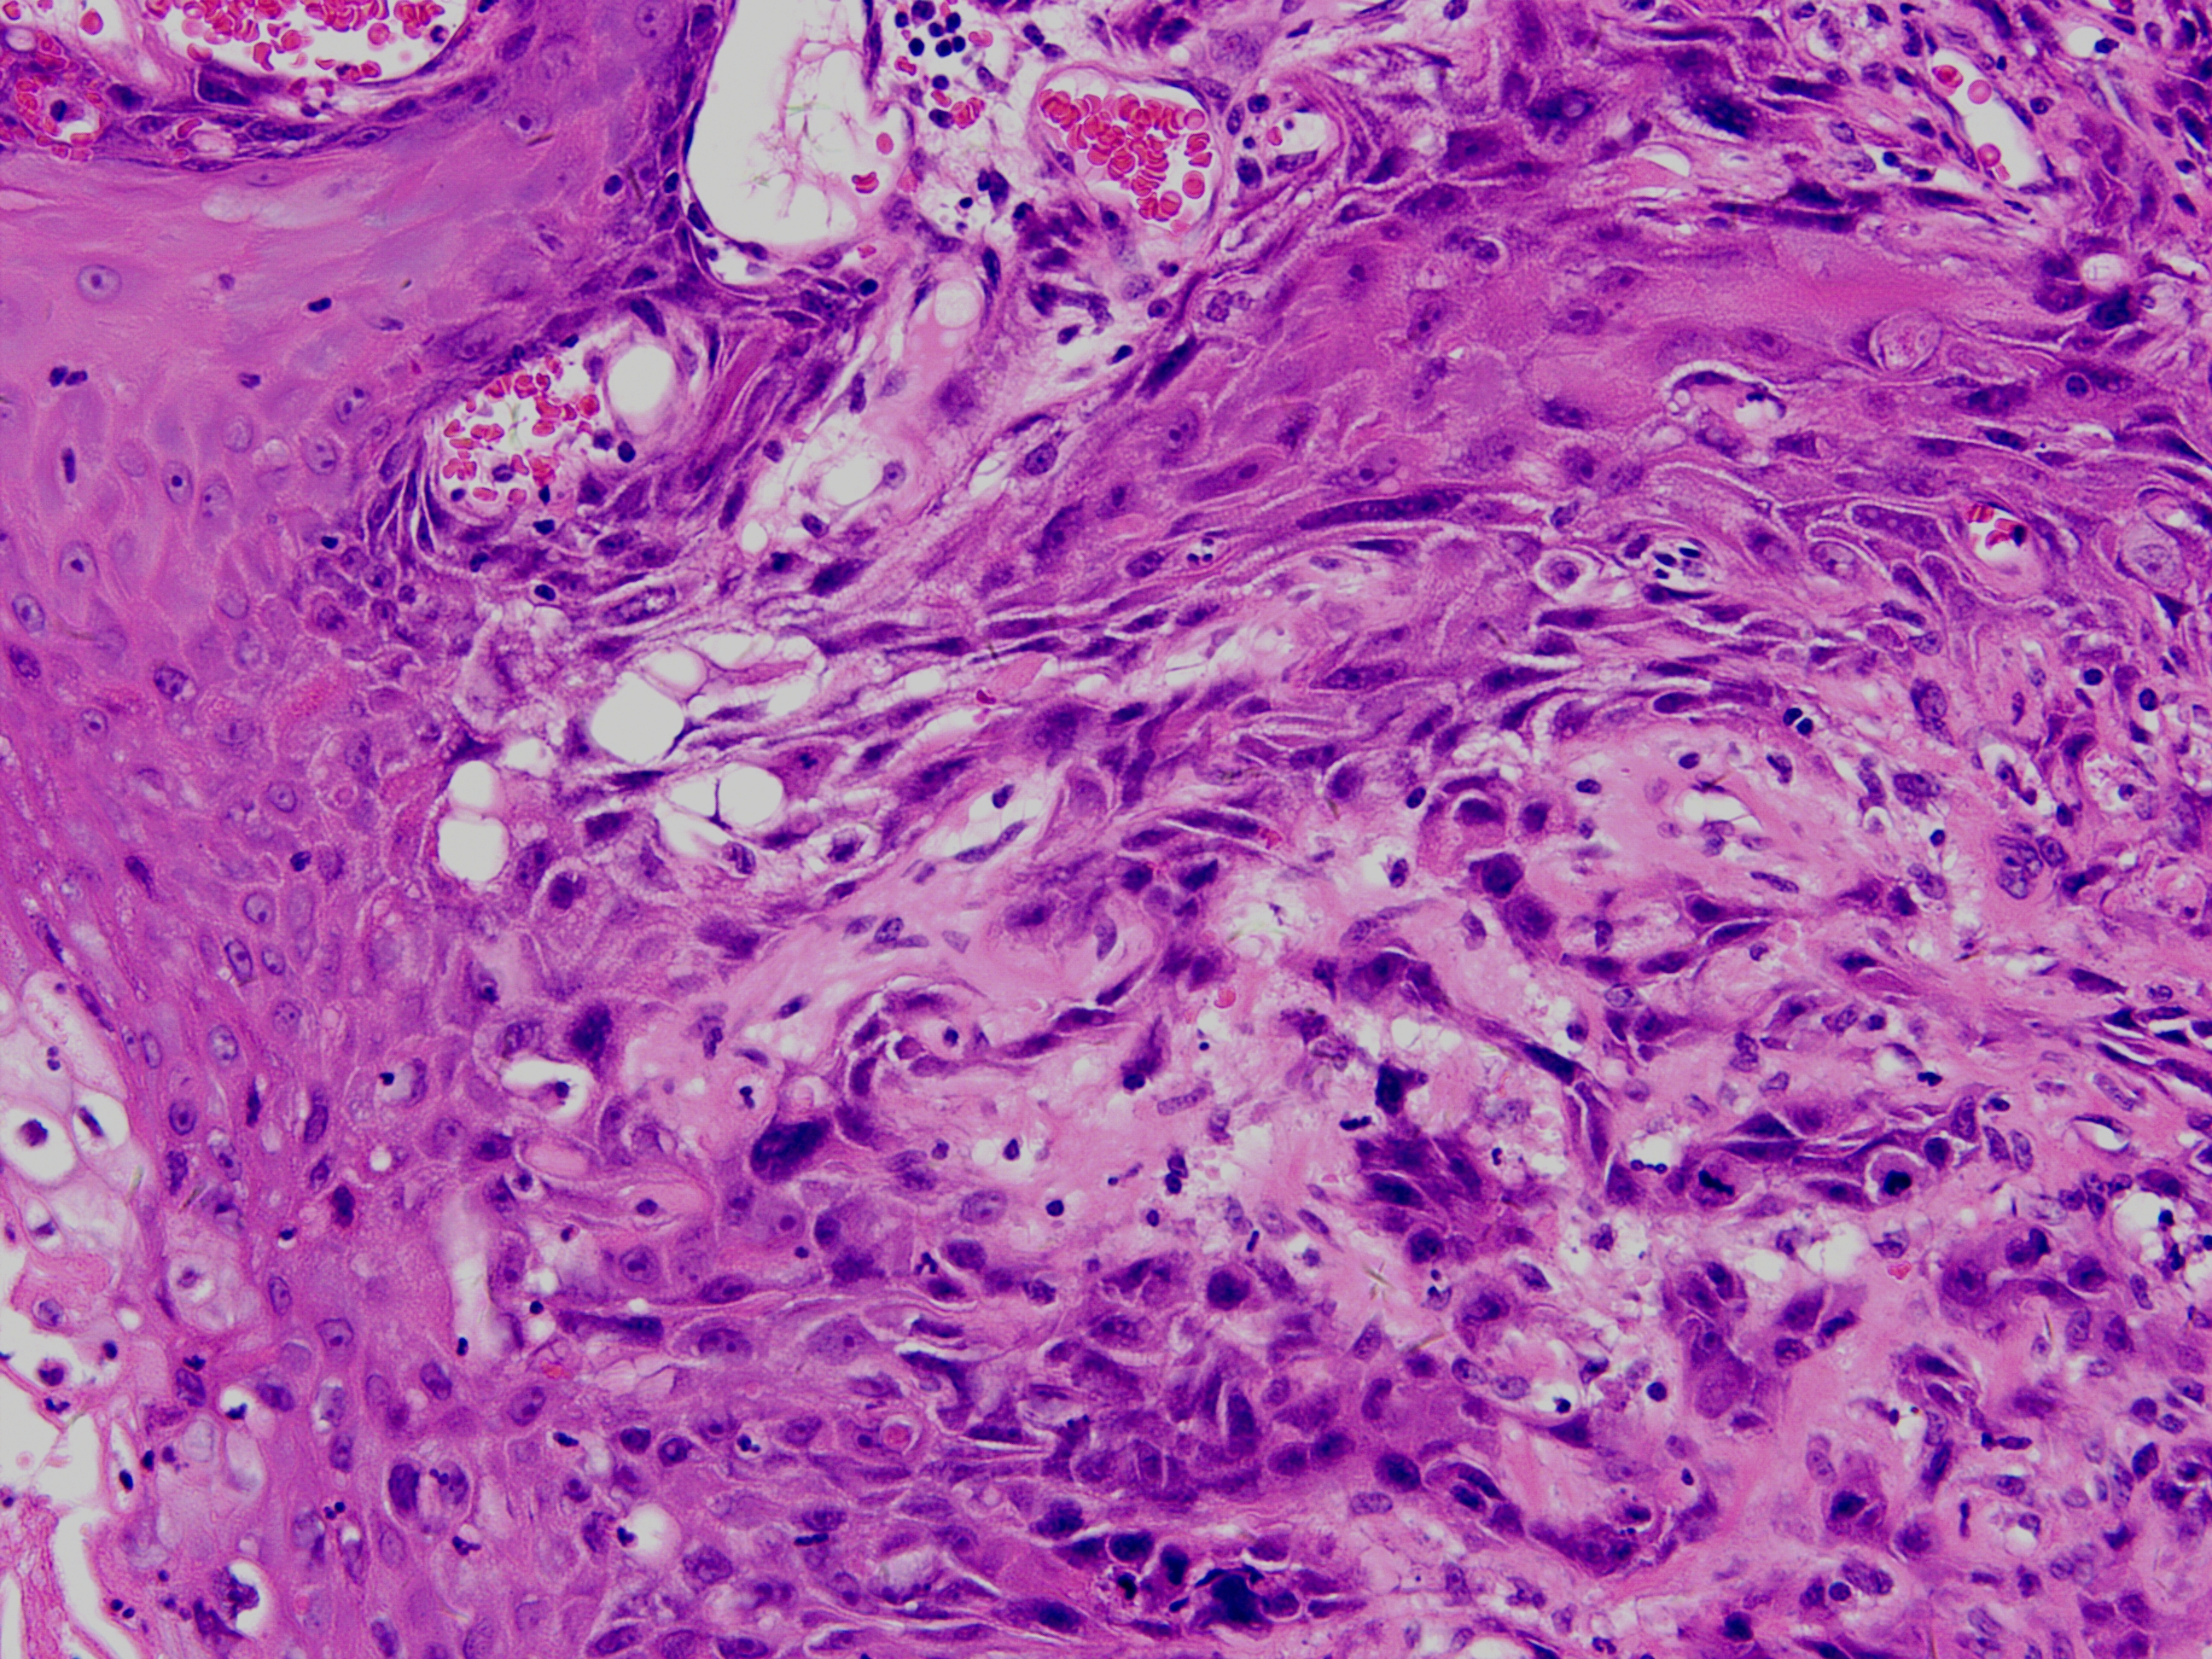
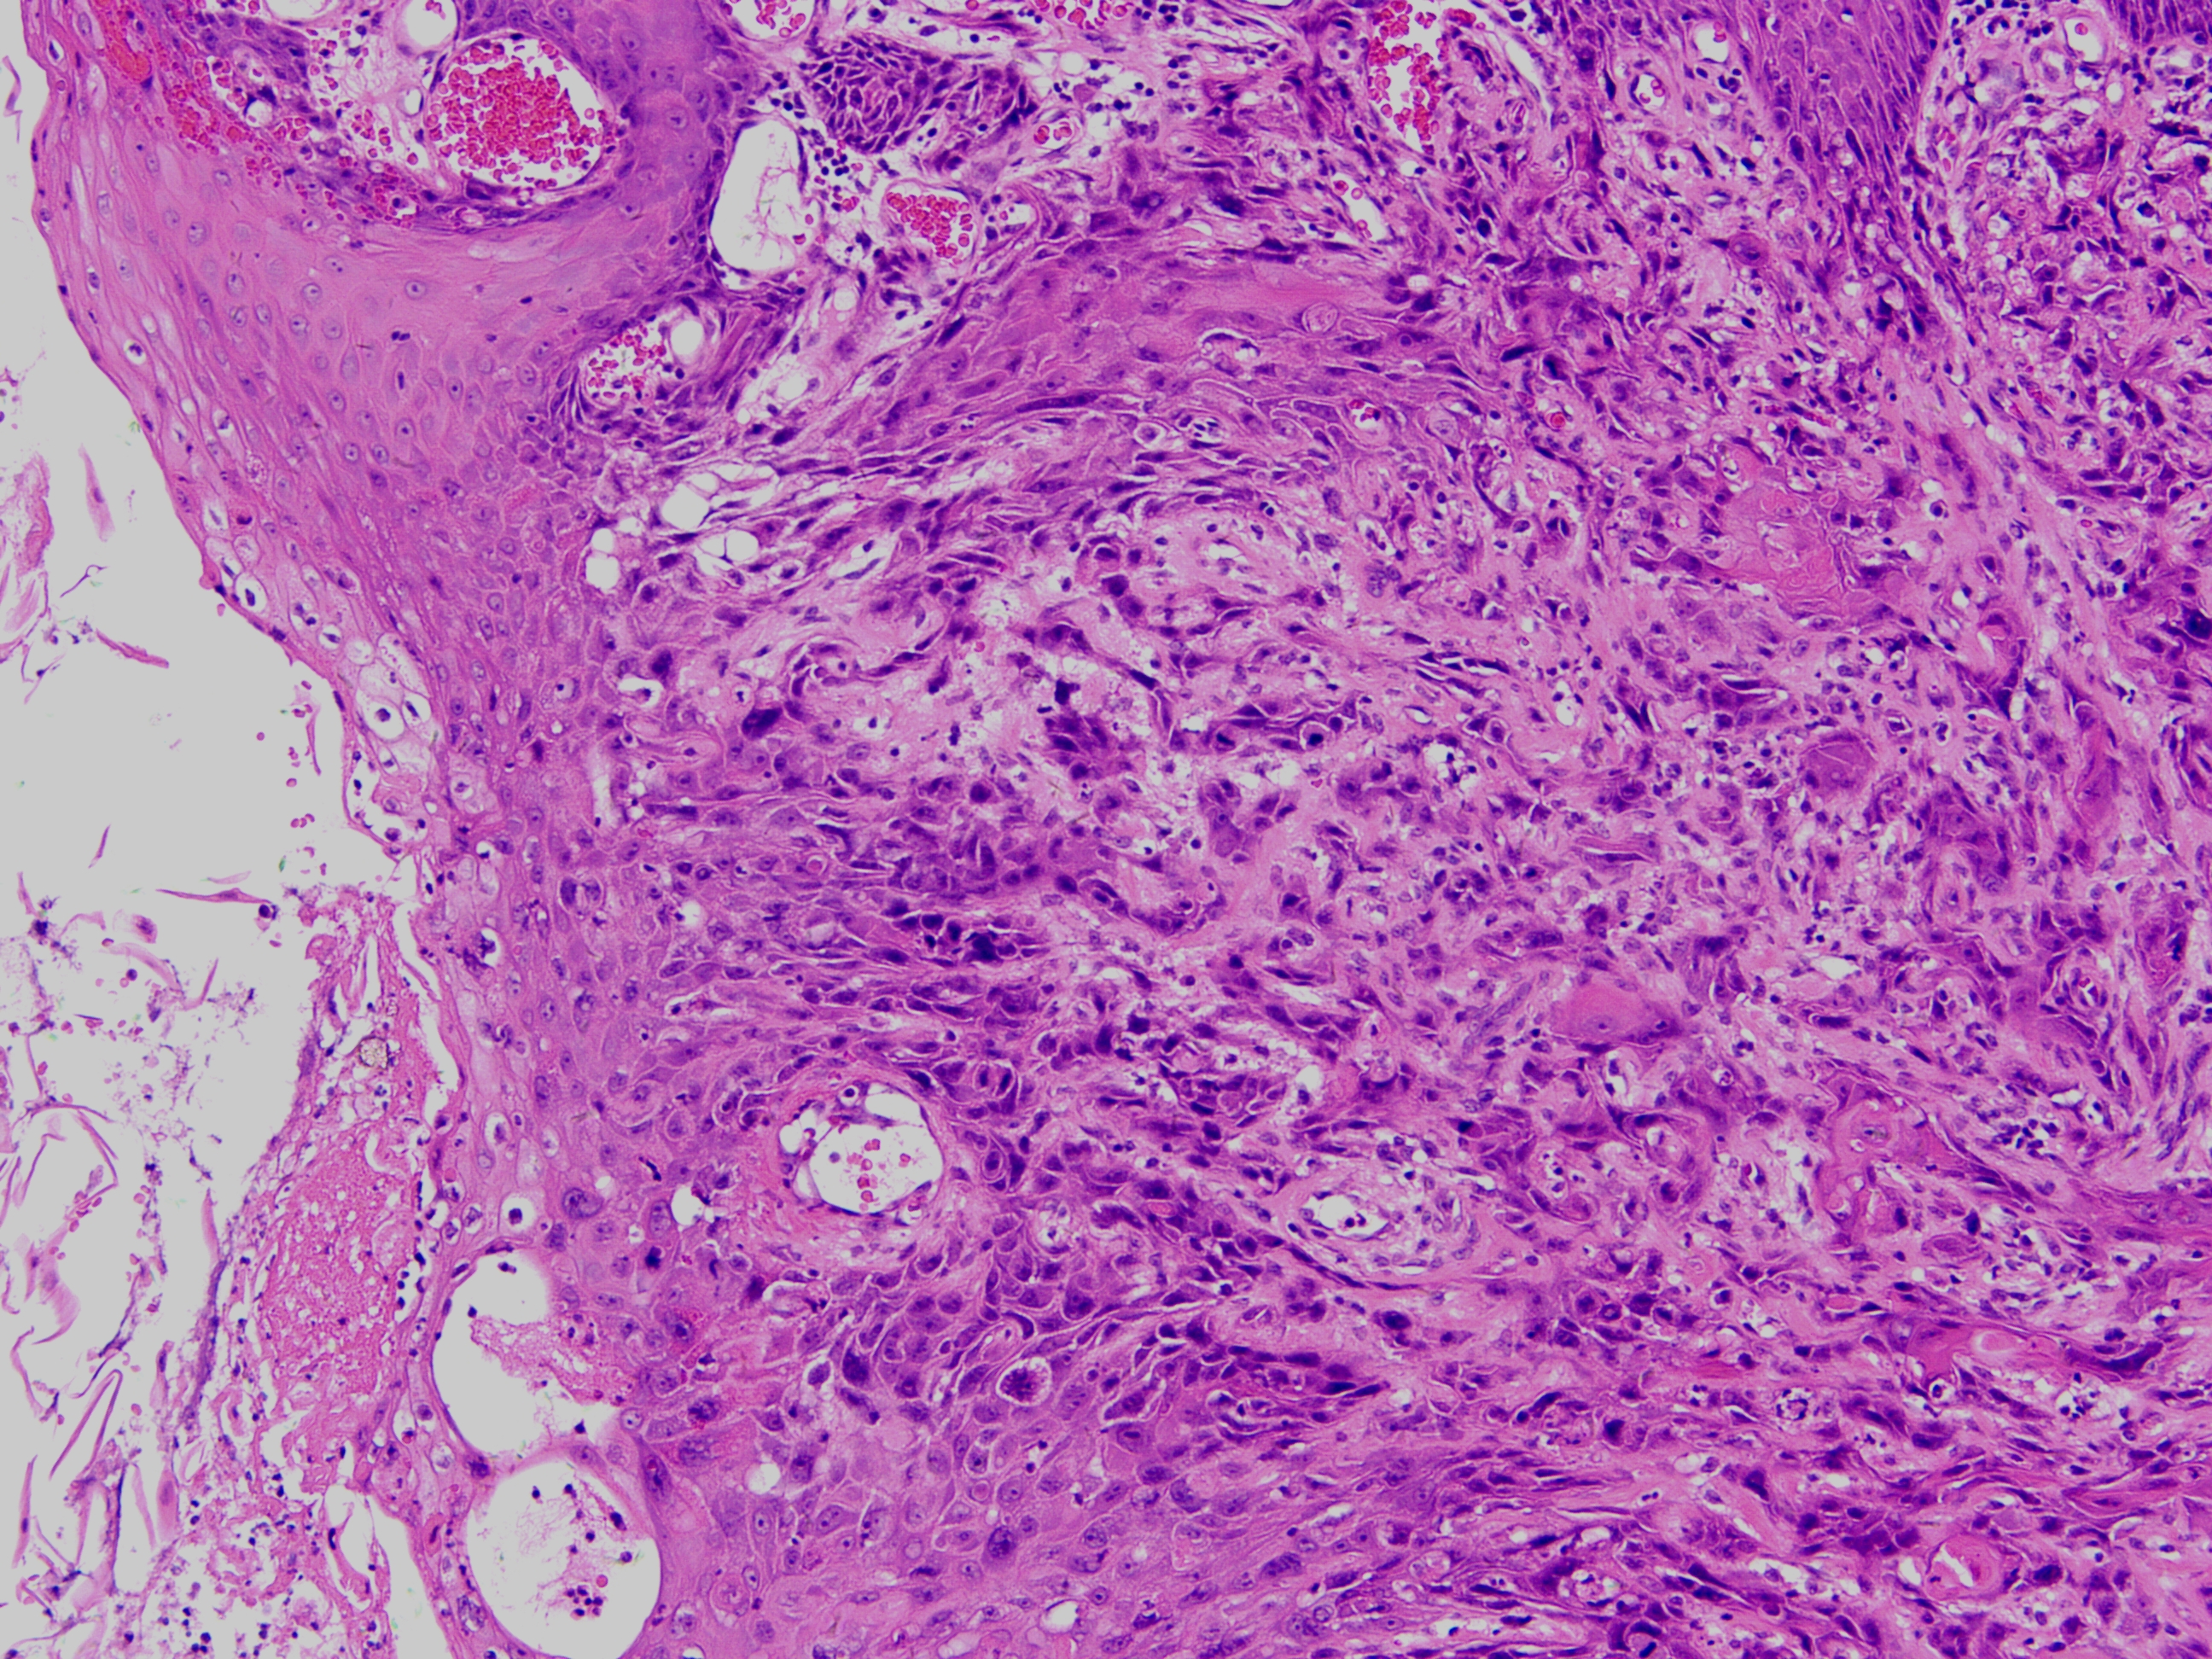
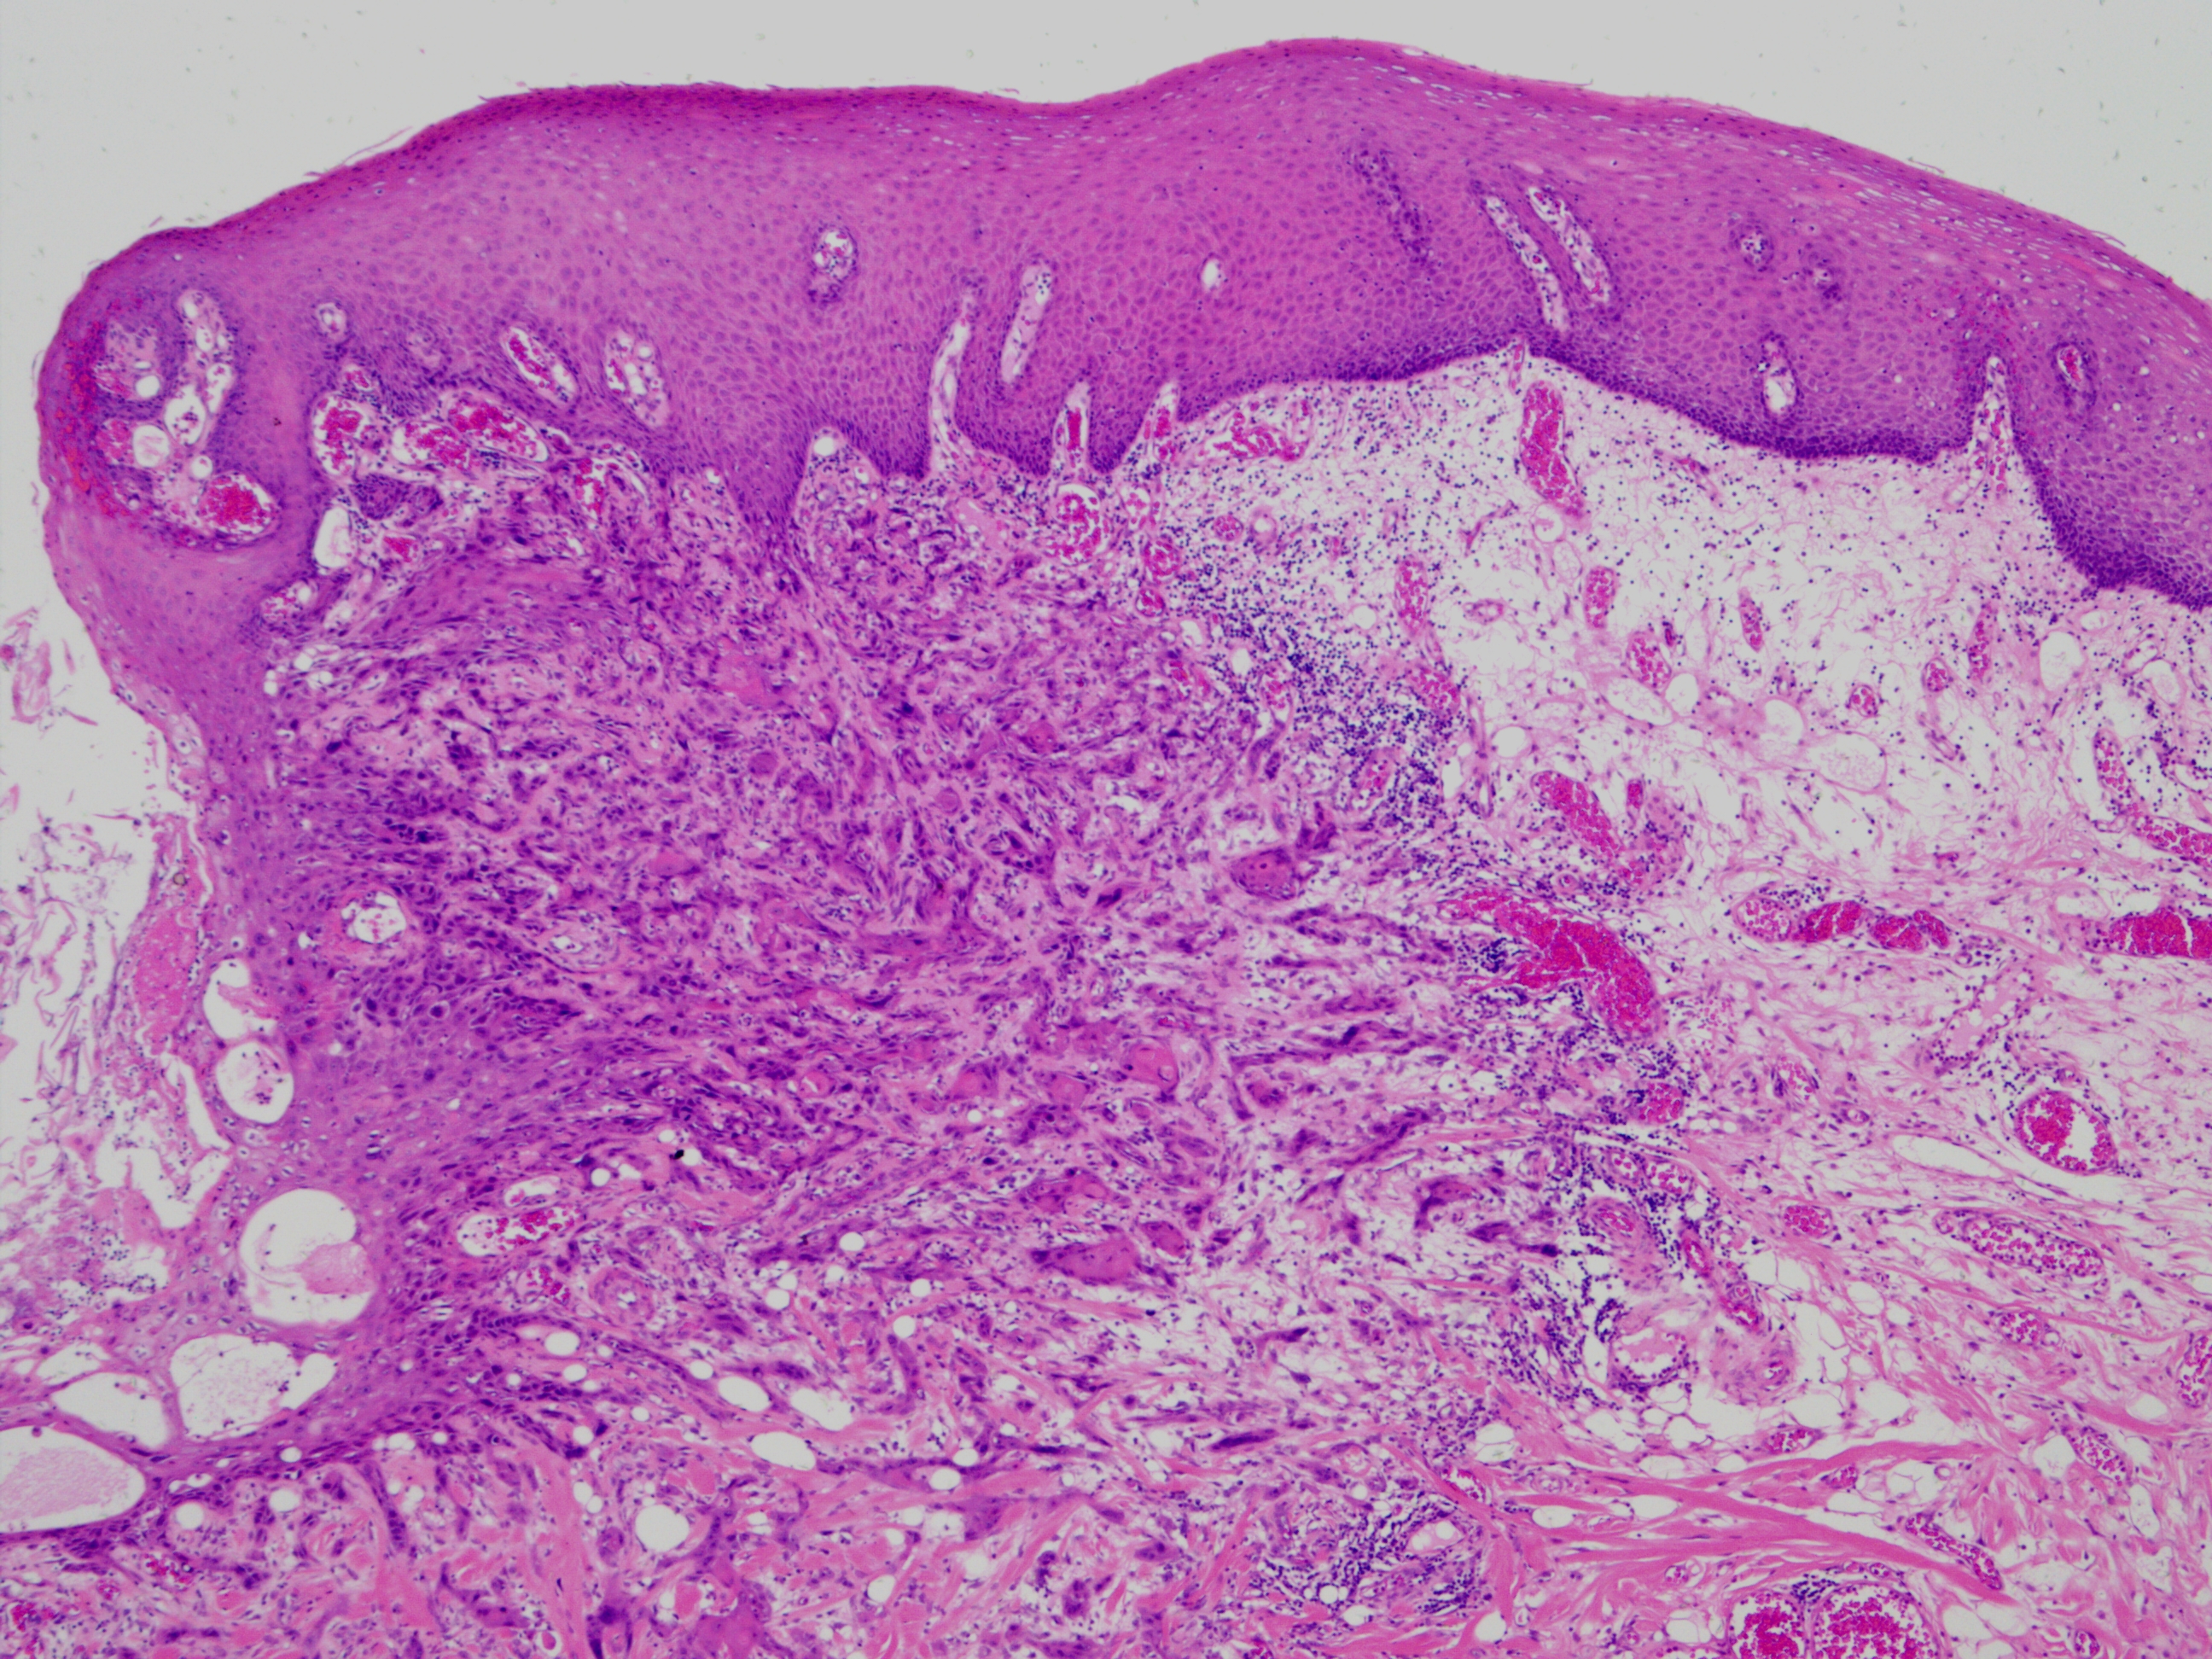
H&E section from the buccal mucosa showing the tumor at original magnifications of x200, x100 and x40, in that order.
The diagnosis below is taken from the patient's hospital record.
Diagnosis: squamous cell carcinoma